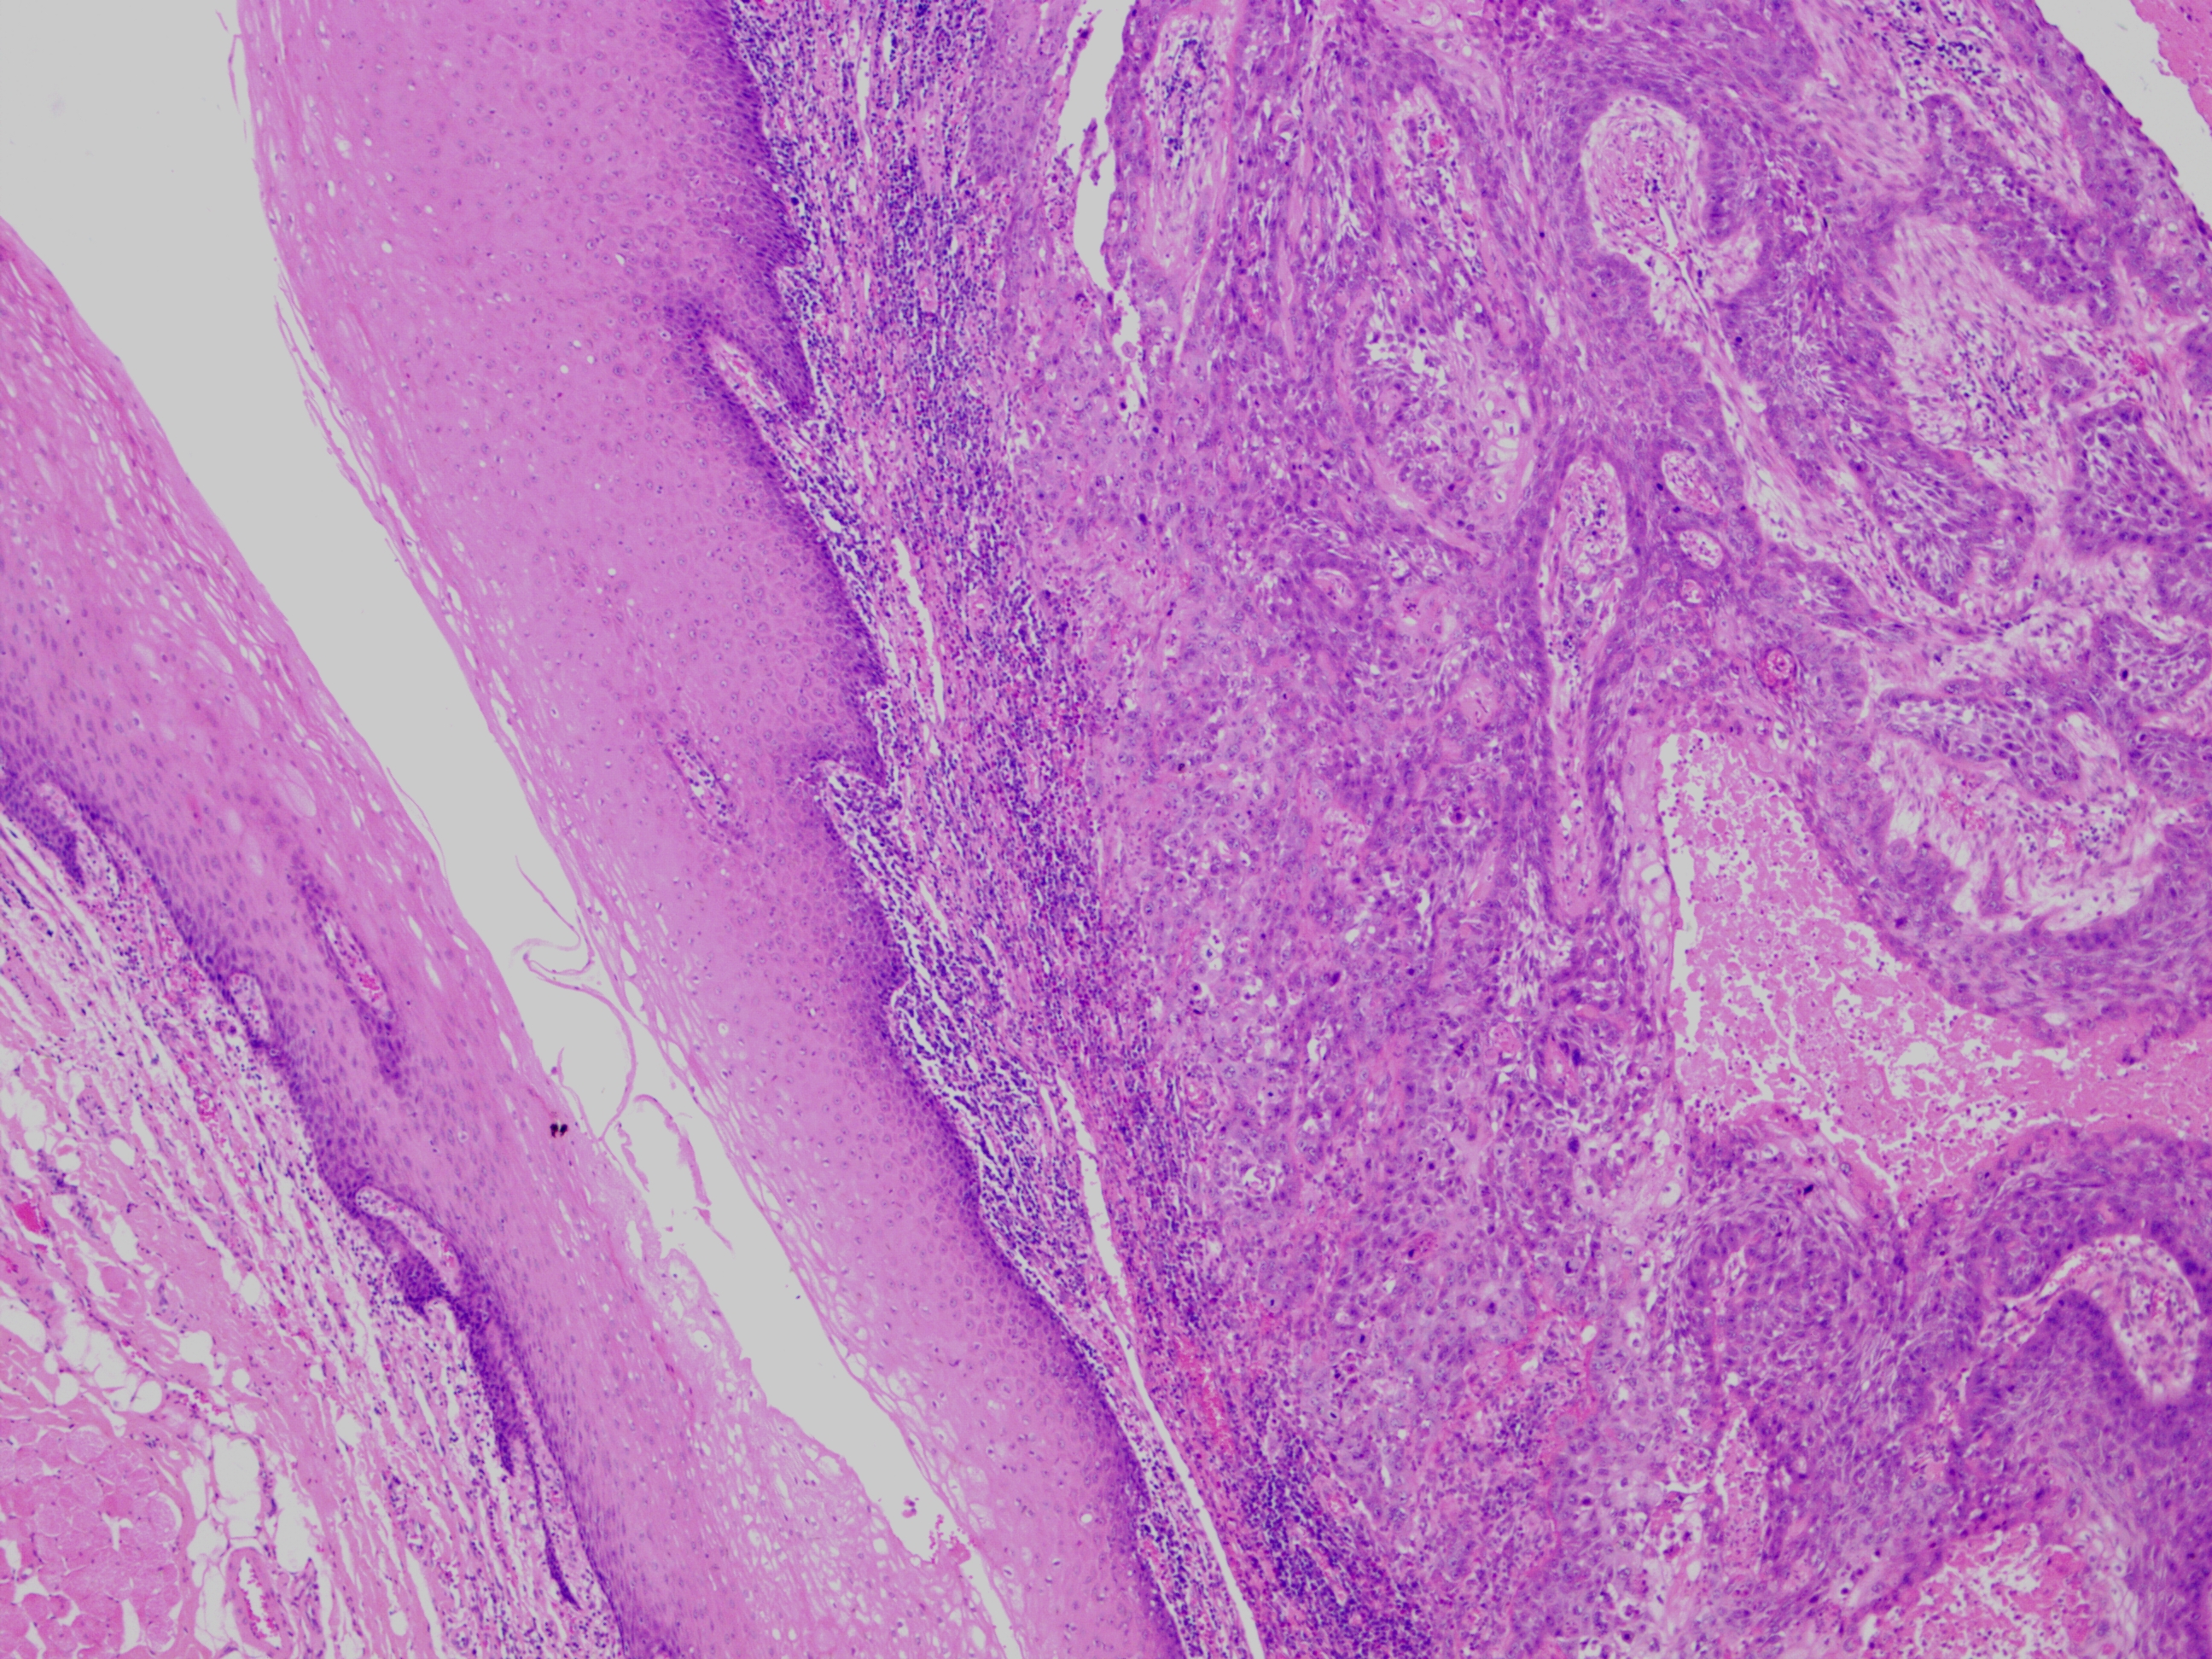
Image 1: H&E stain, total magnification 40×.
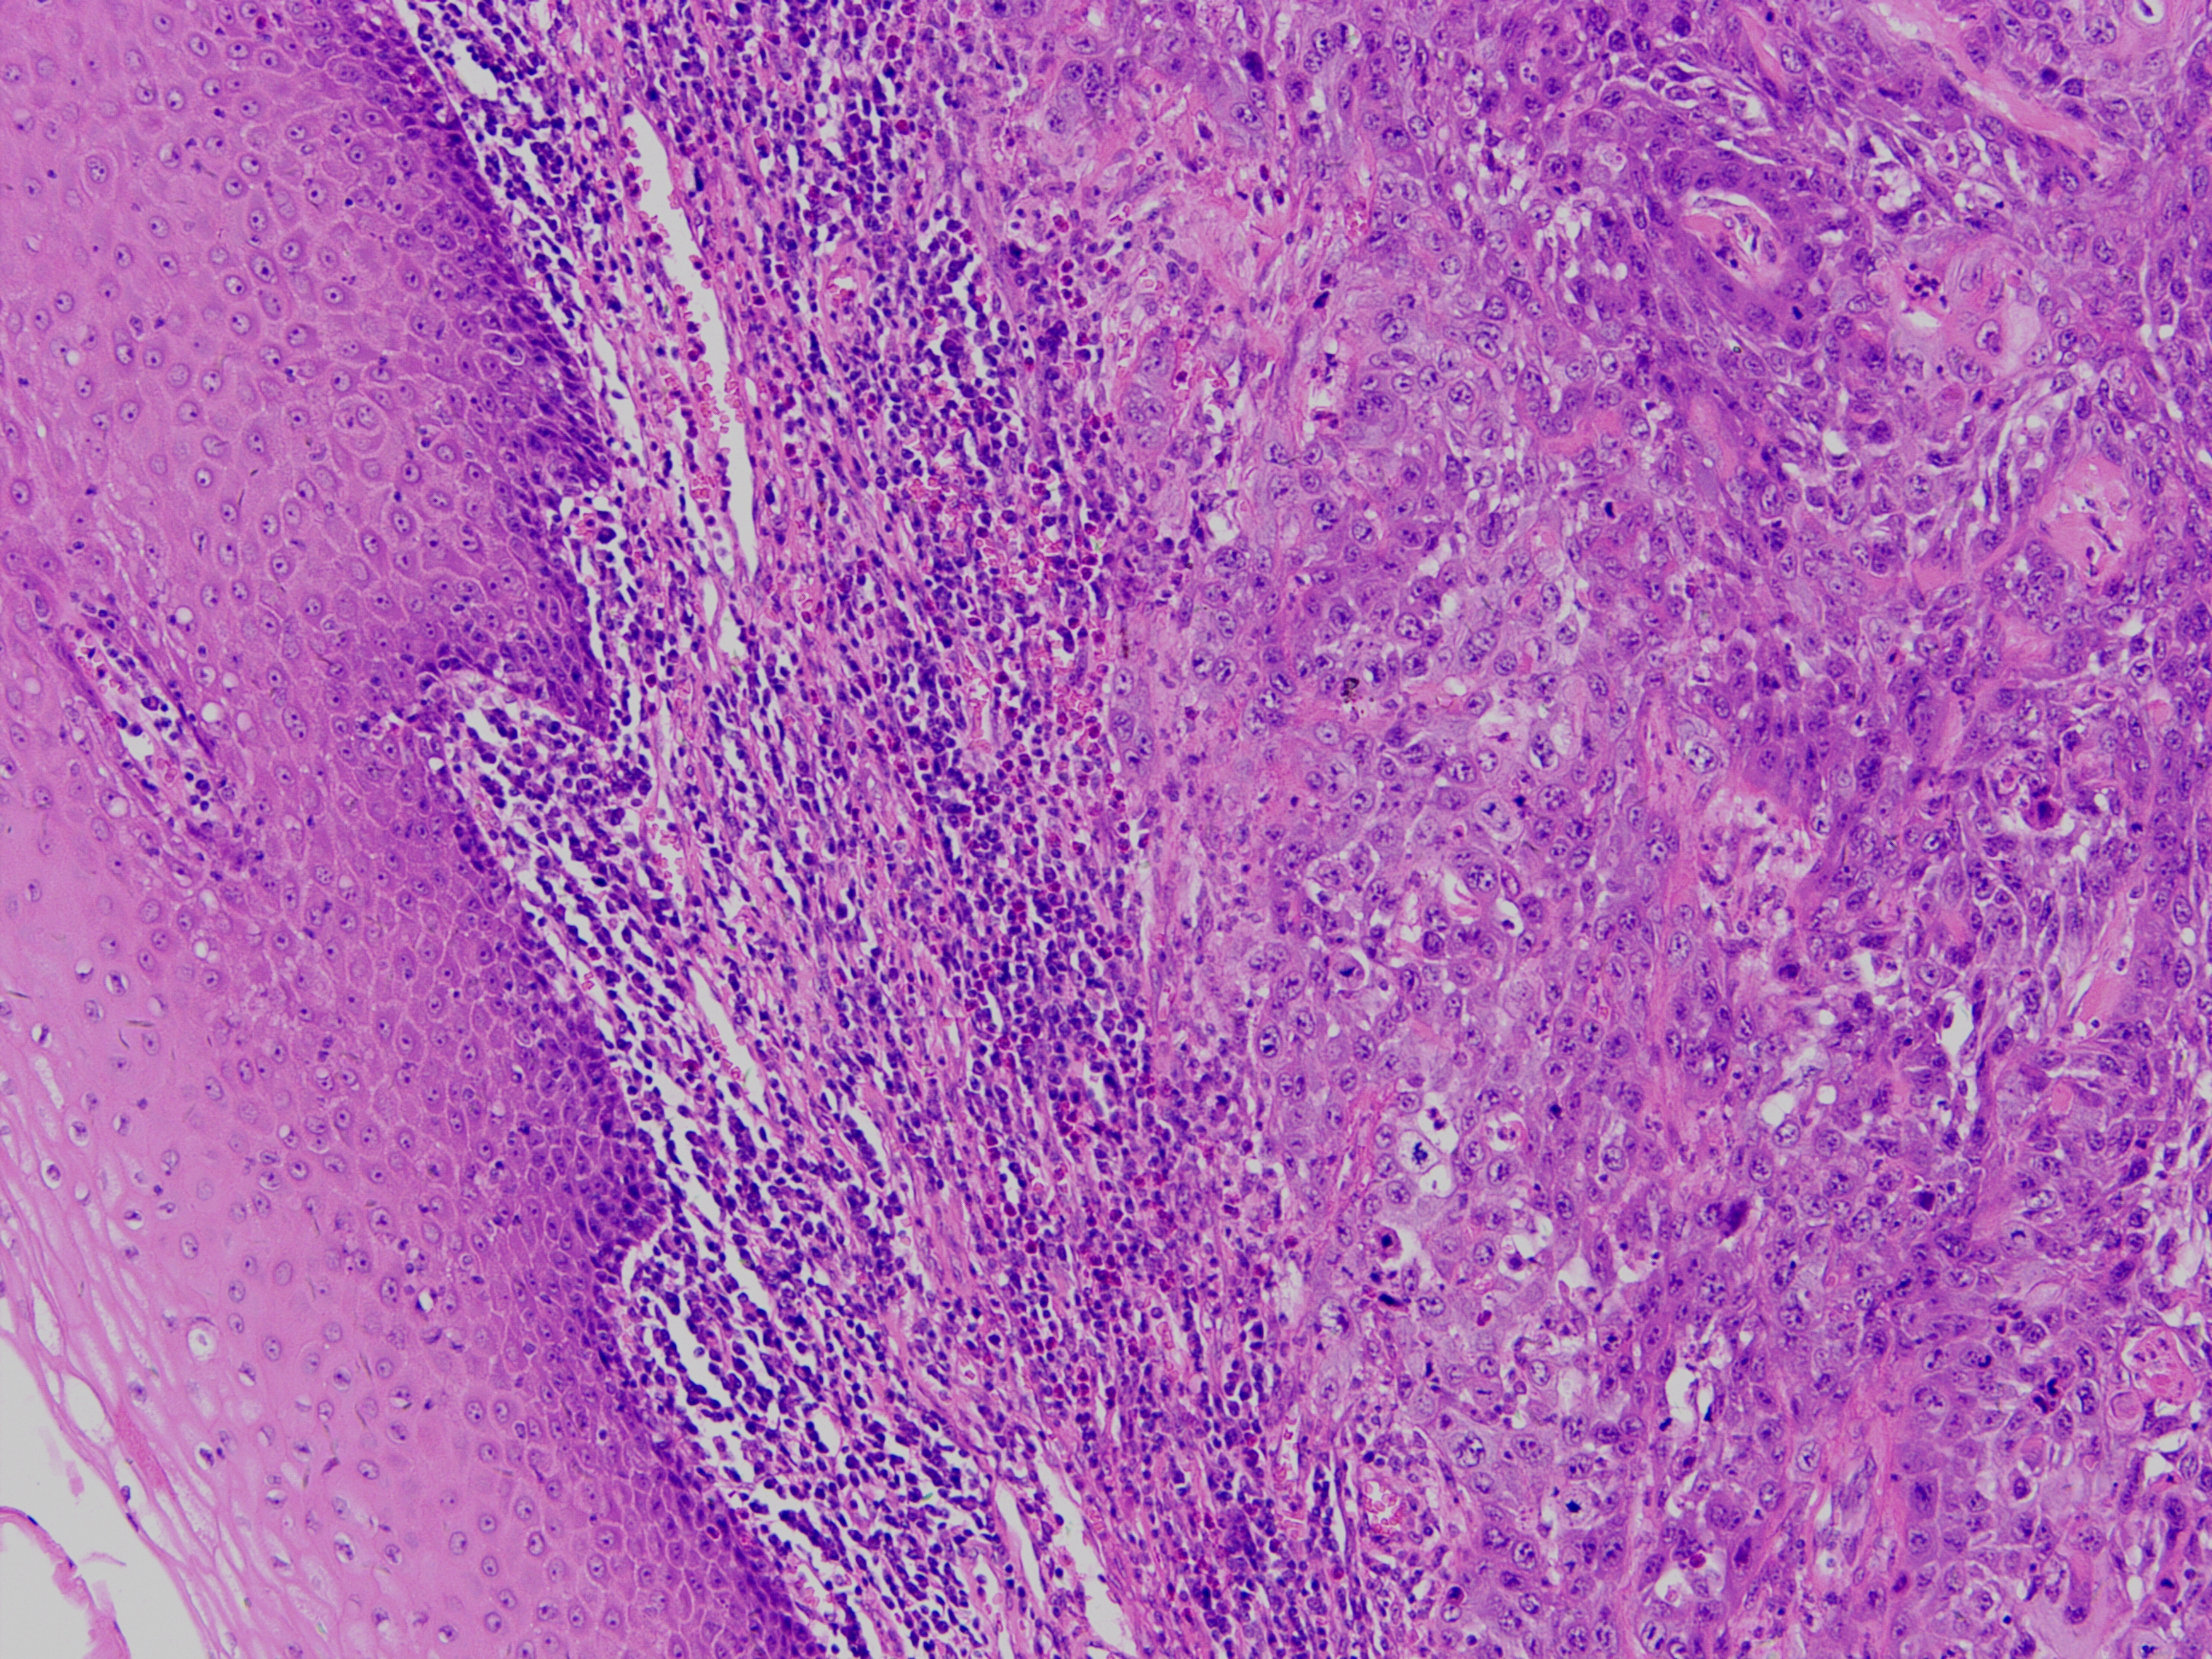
Image 2: H&E stain, total magnification 100×.
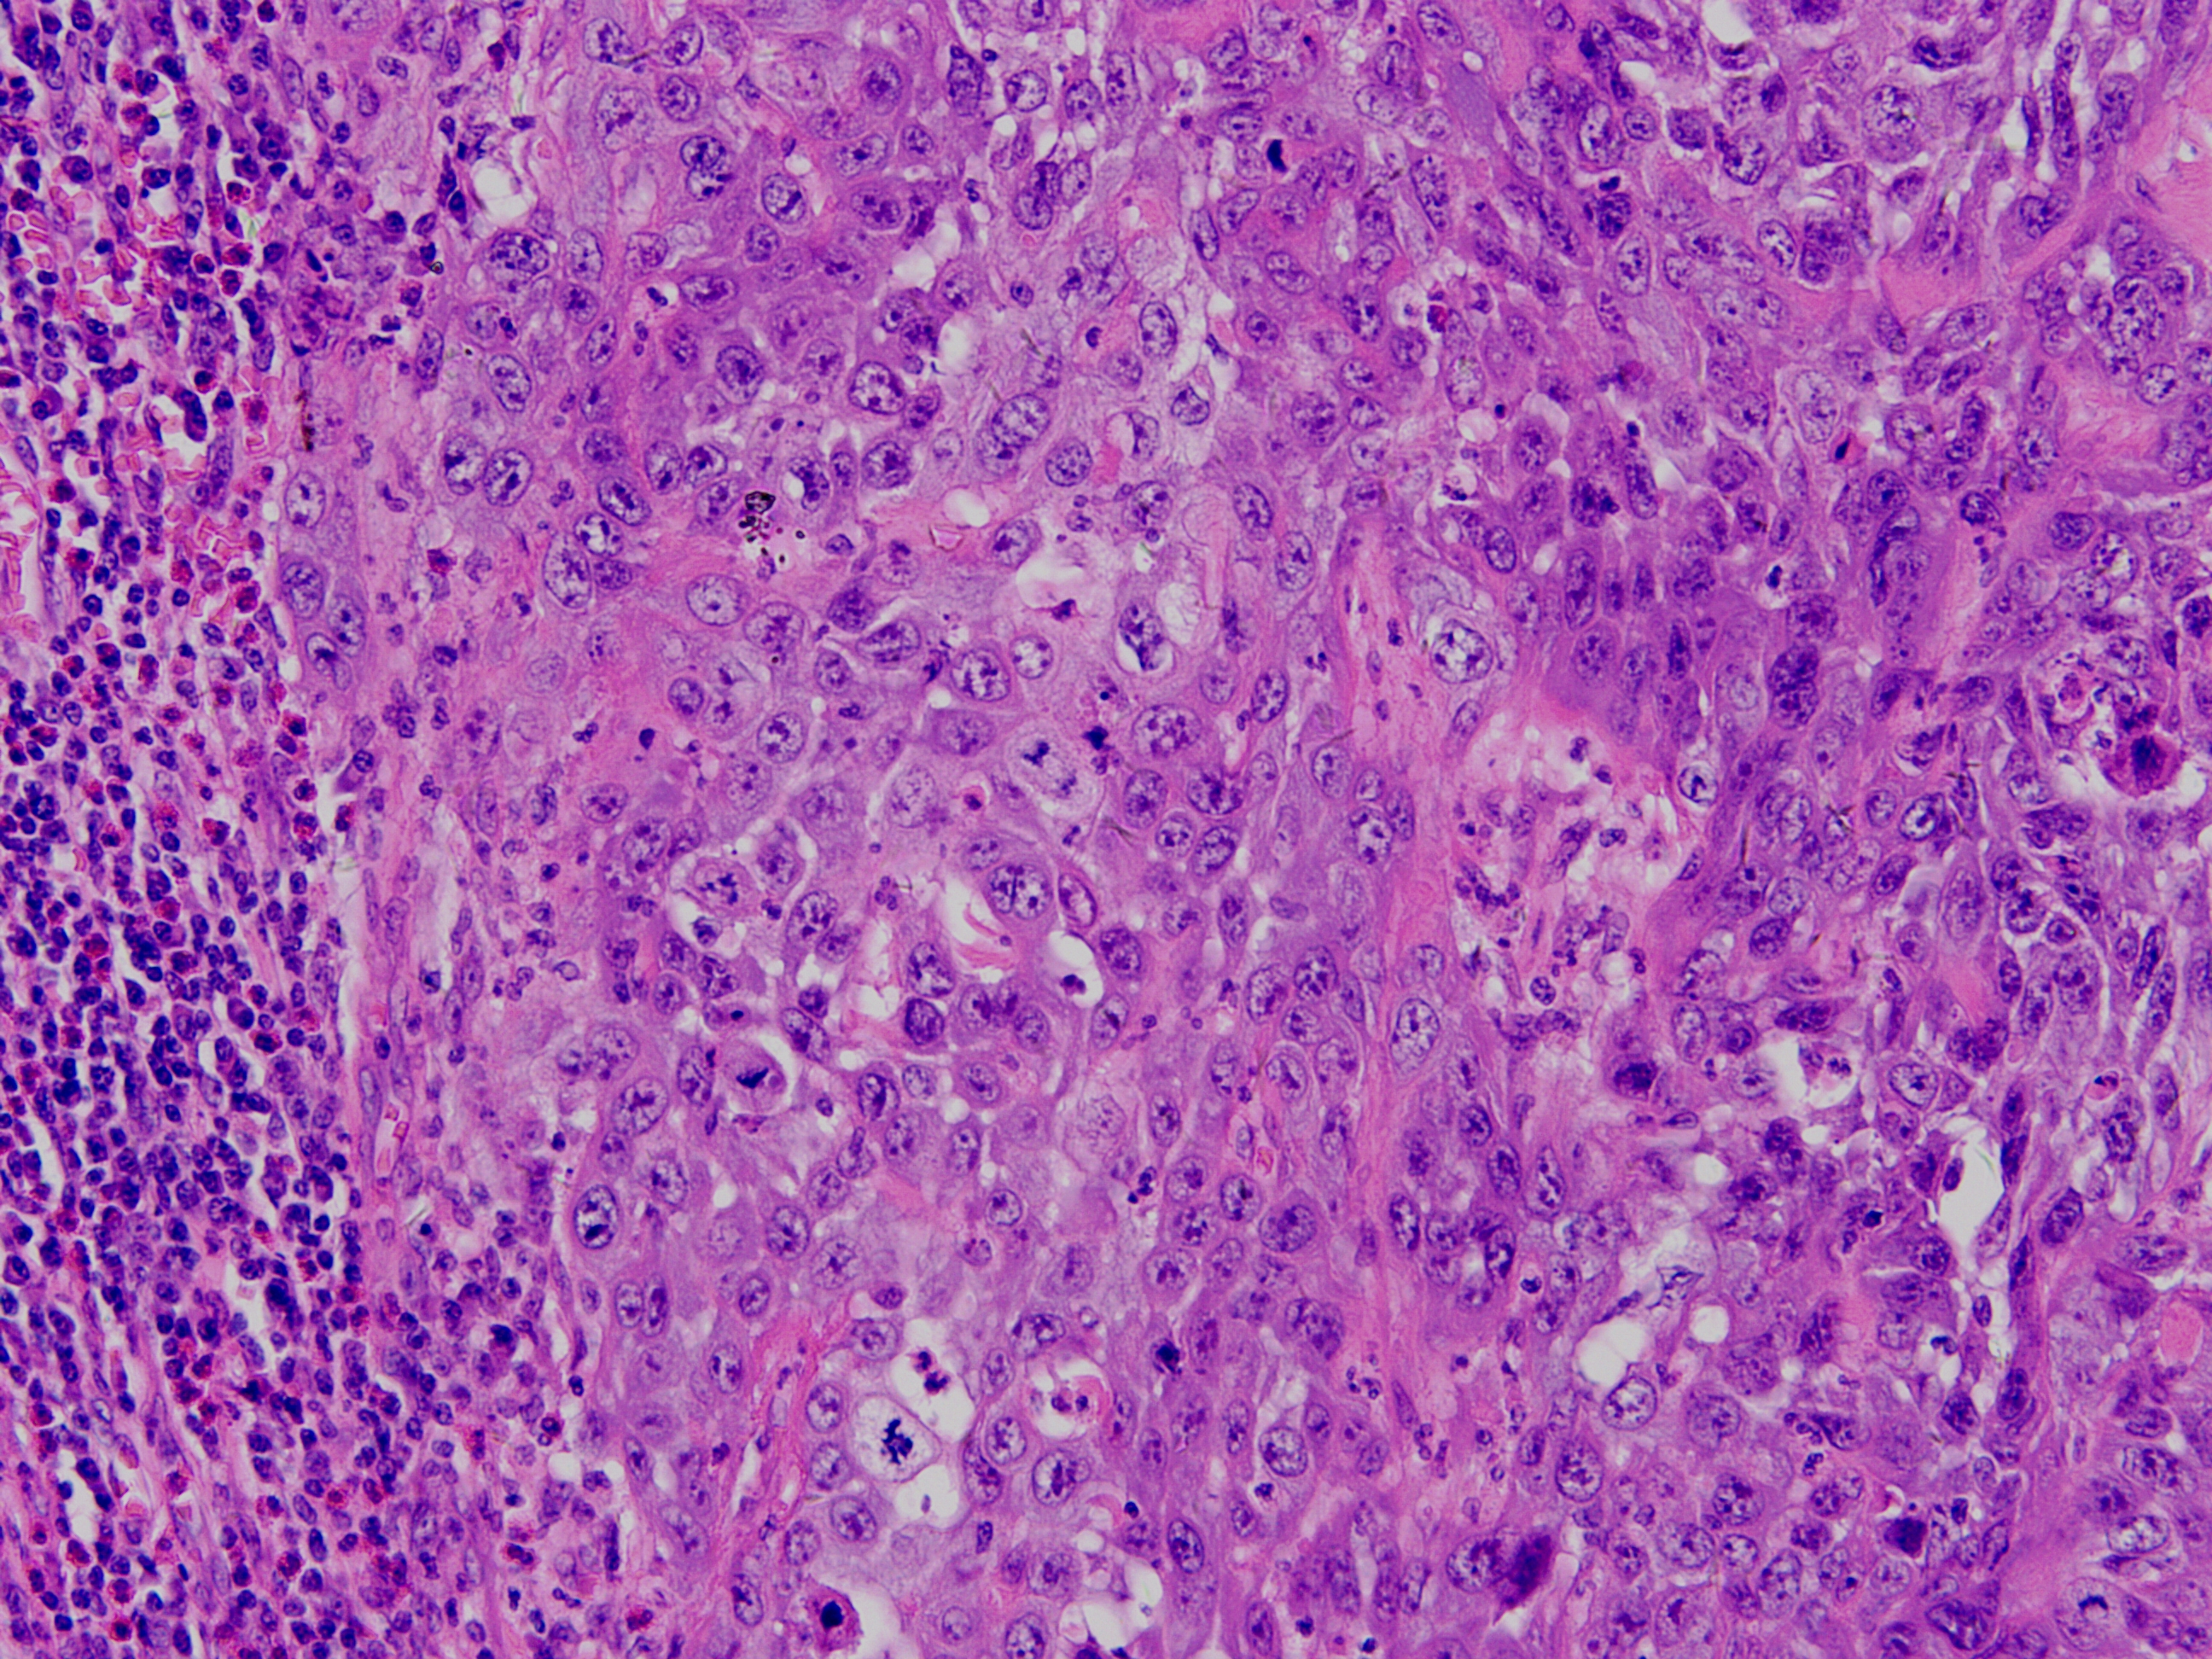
Image 3: H&E stain, total magnification 200×.
Light microscopy, hematoxylin and eosin stain, tissue from the buccal mucosa. In view is the tumor.
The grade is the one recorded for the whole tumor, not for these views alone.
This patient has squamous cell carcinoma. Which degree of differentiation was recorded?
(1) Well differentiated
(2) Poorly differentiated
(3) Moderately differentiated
Moderately differentiated (option 3).